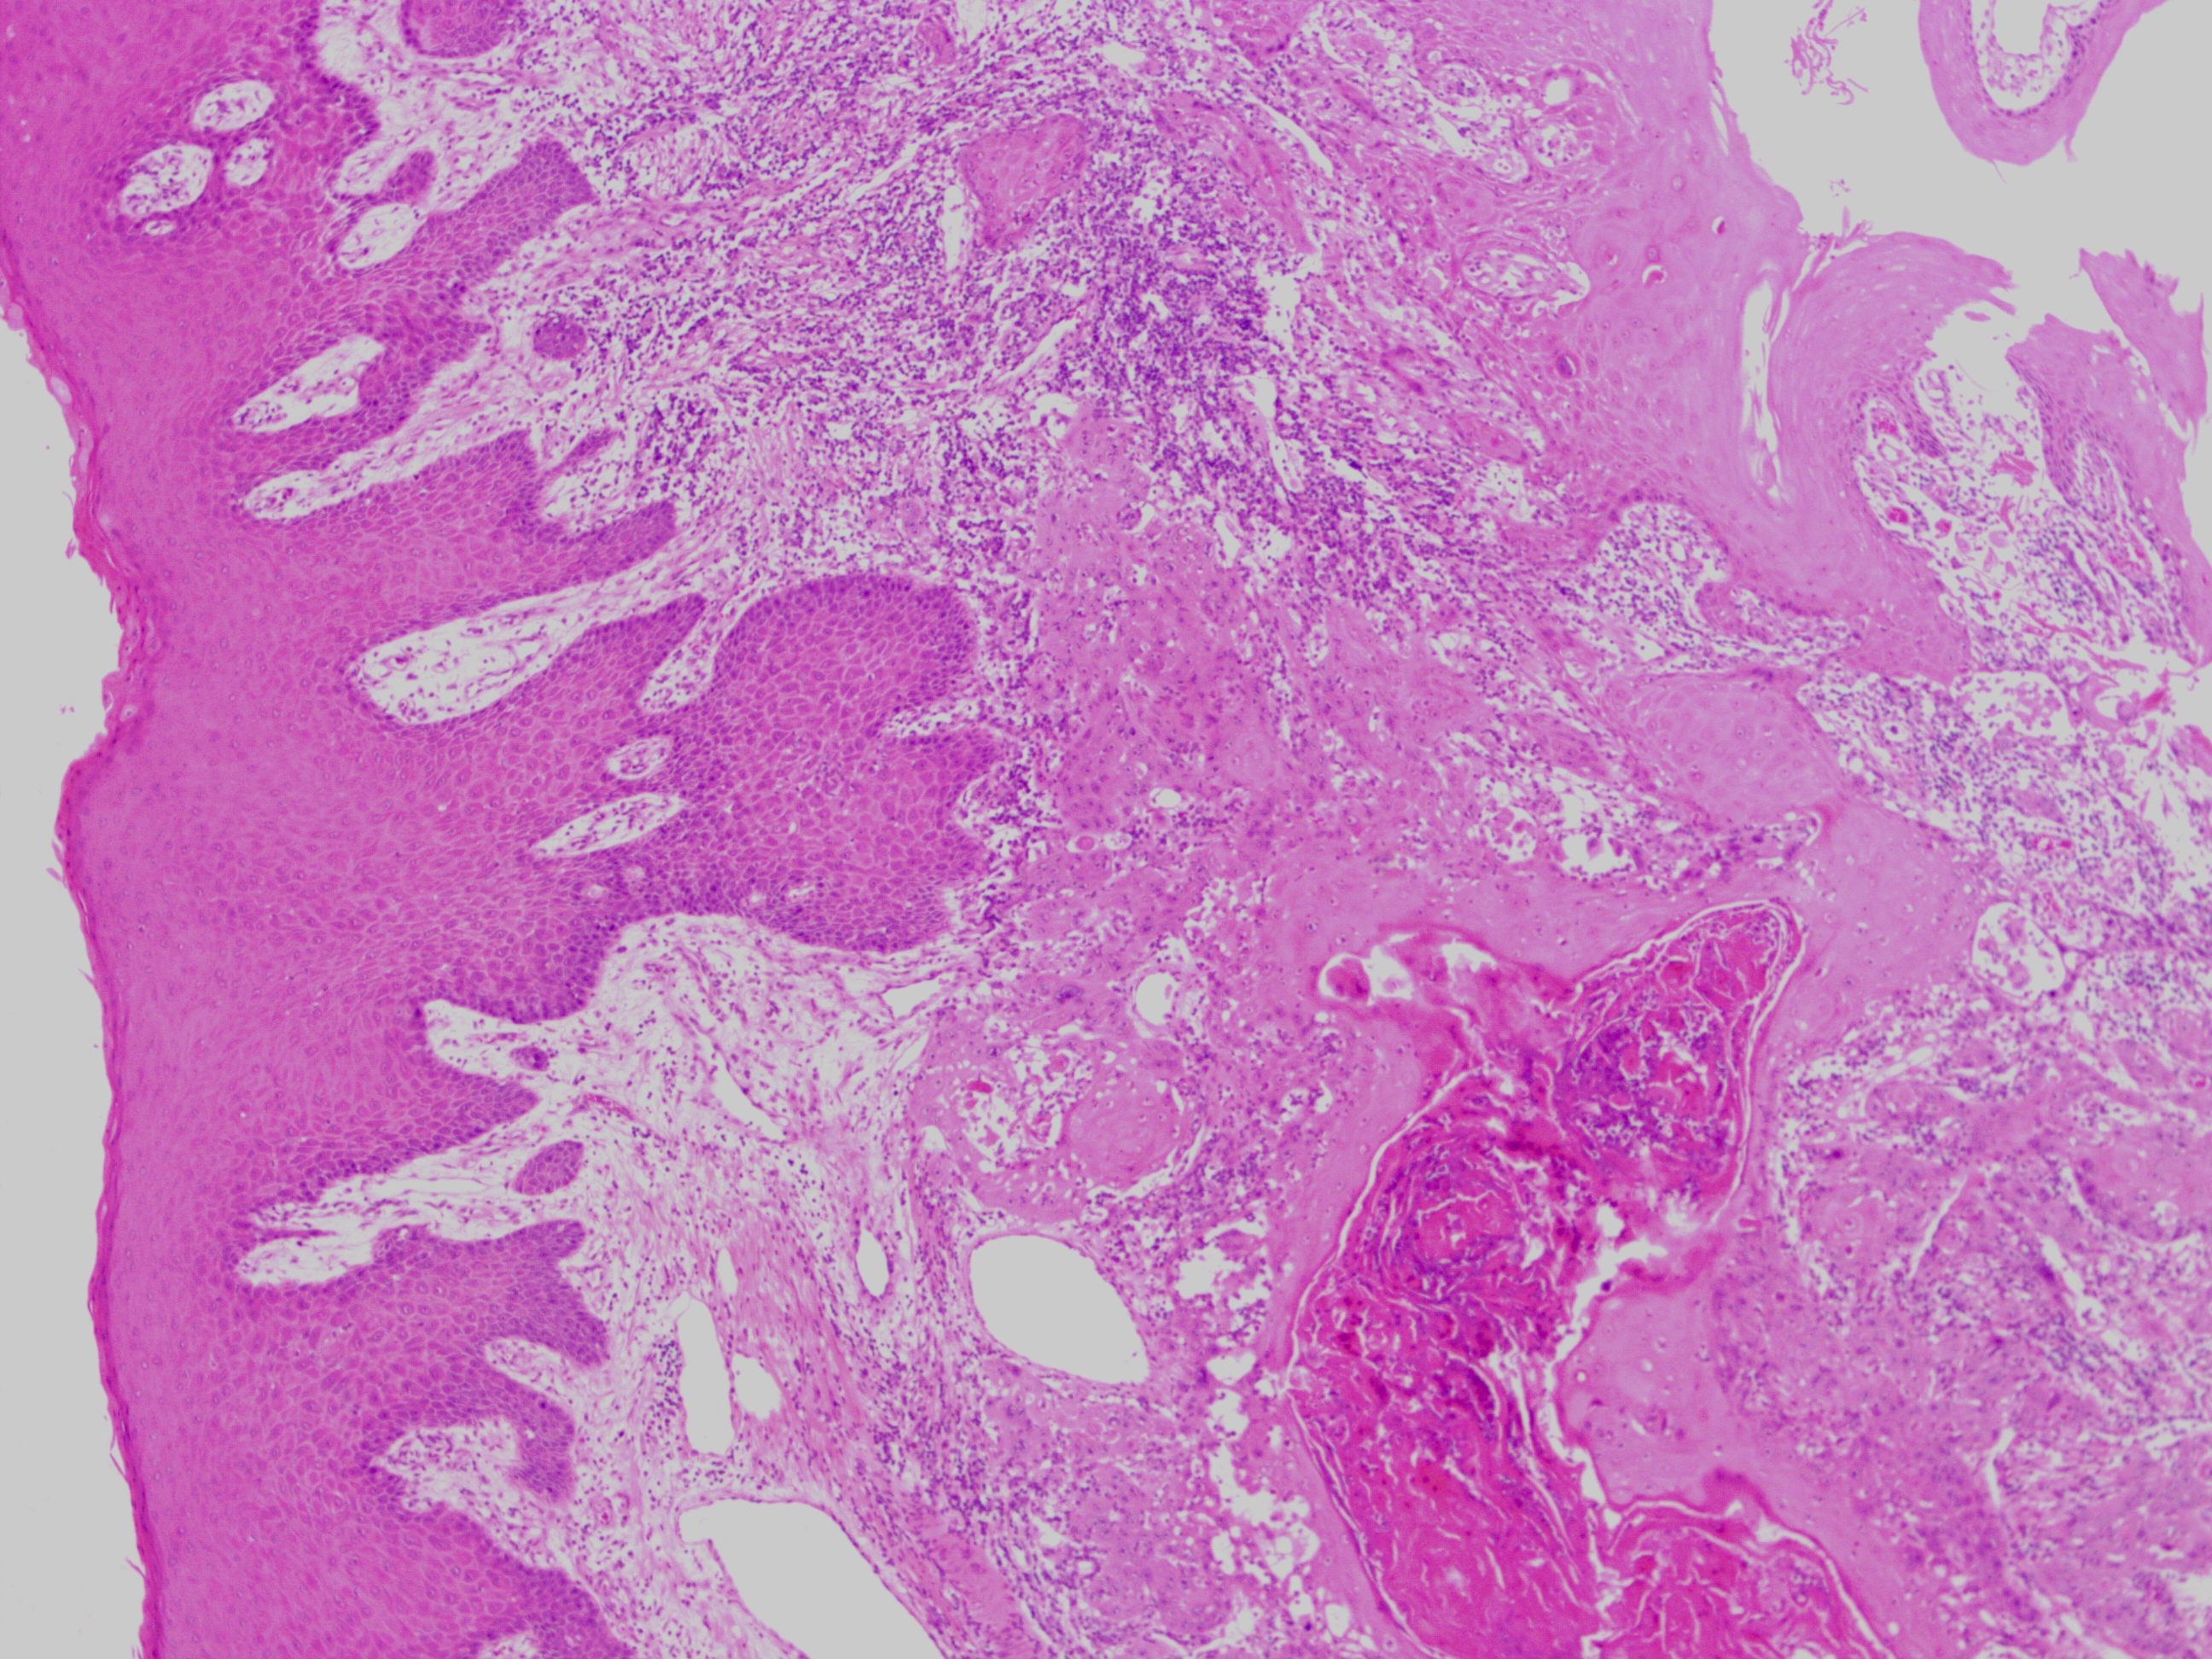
Figure 1. H&E, original magnification ×40.
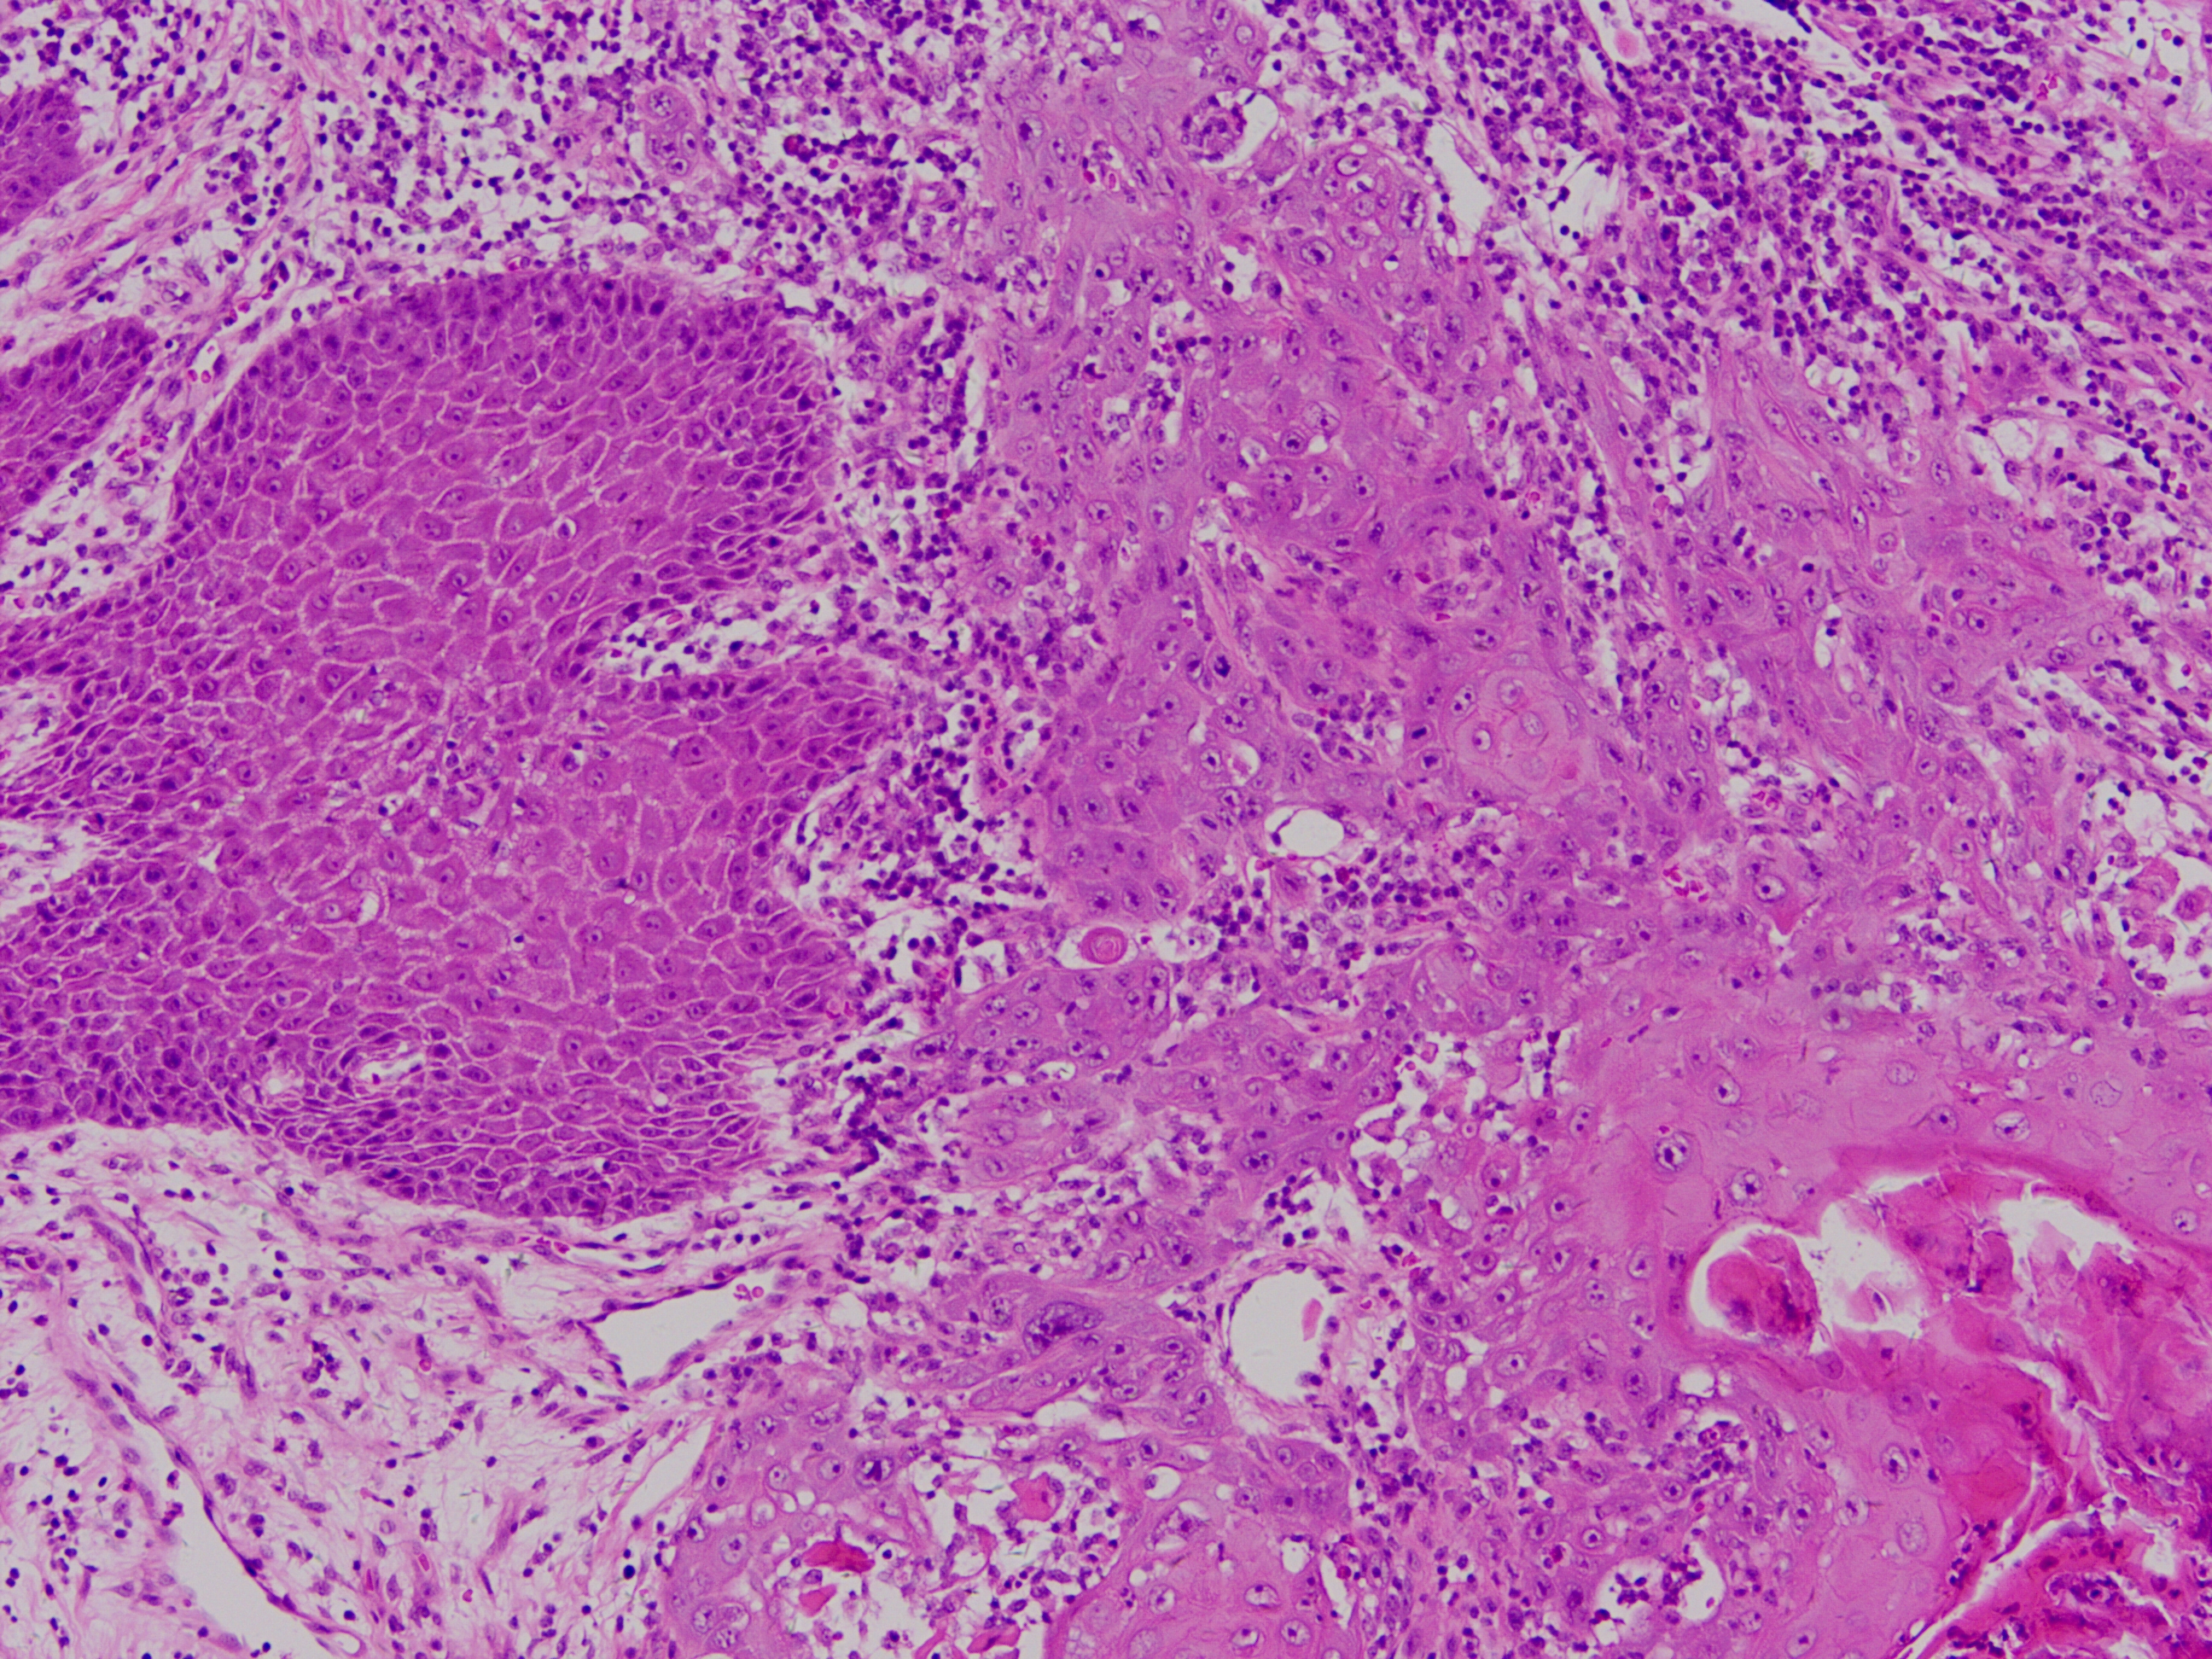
Figure 2. H&E, original magnification ×100.
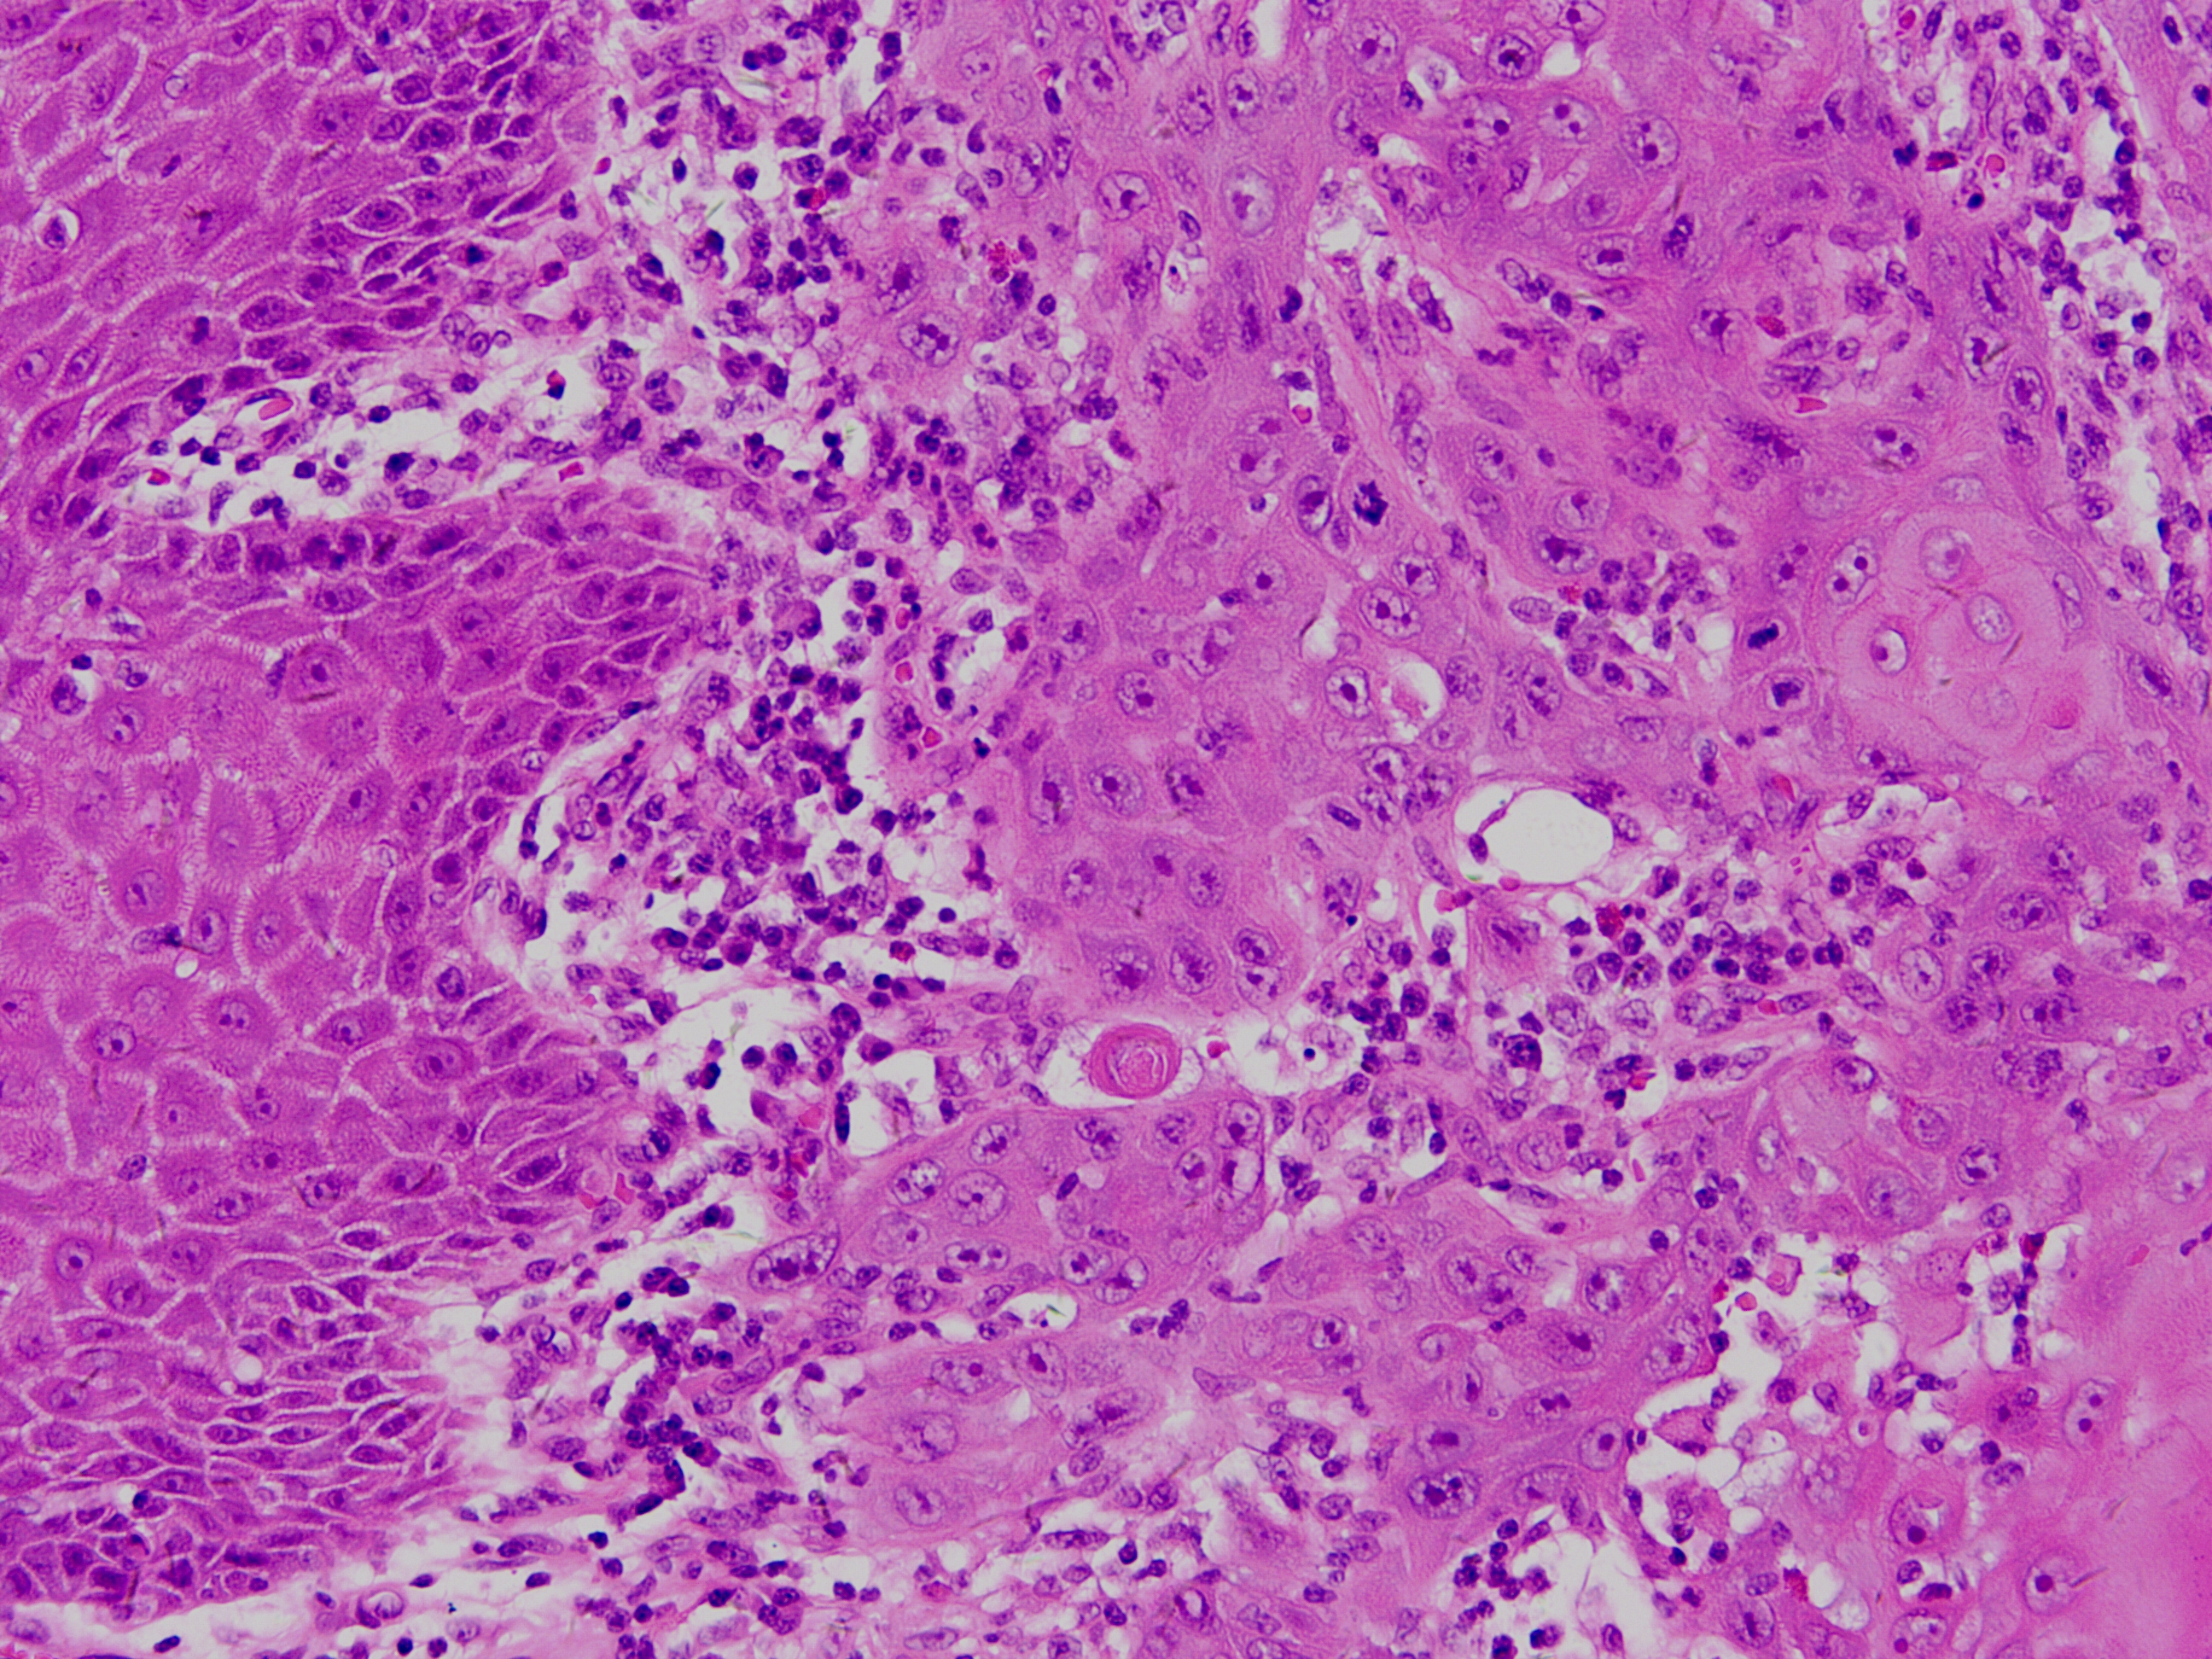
Figure 3. H&E, original magnification ×200.
Three microscope photos: a lesion removed from the gingiva or jaw, stained with H&E, showing the tumor.
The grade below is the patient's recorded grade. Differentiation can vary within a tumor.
The recorded diagnosis is moderately differentiated squamous cell carcinoma (G2).